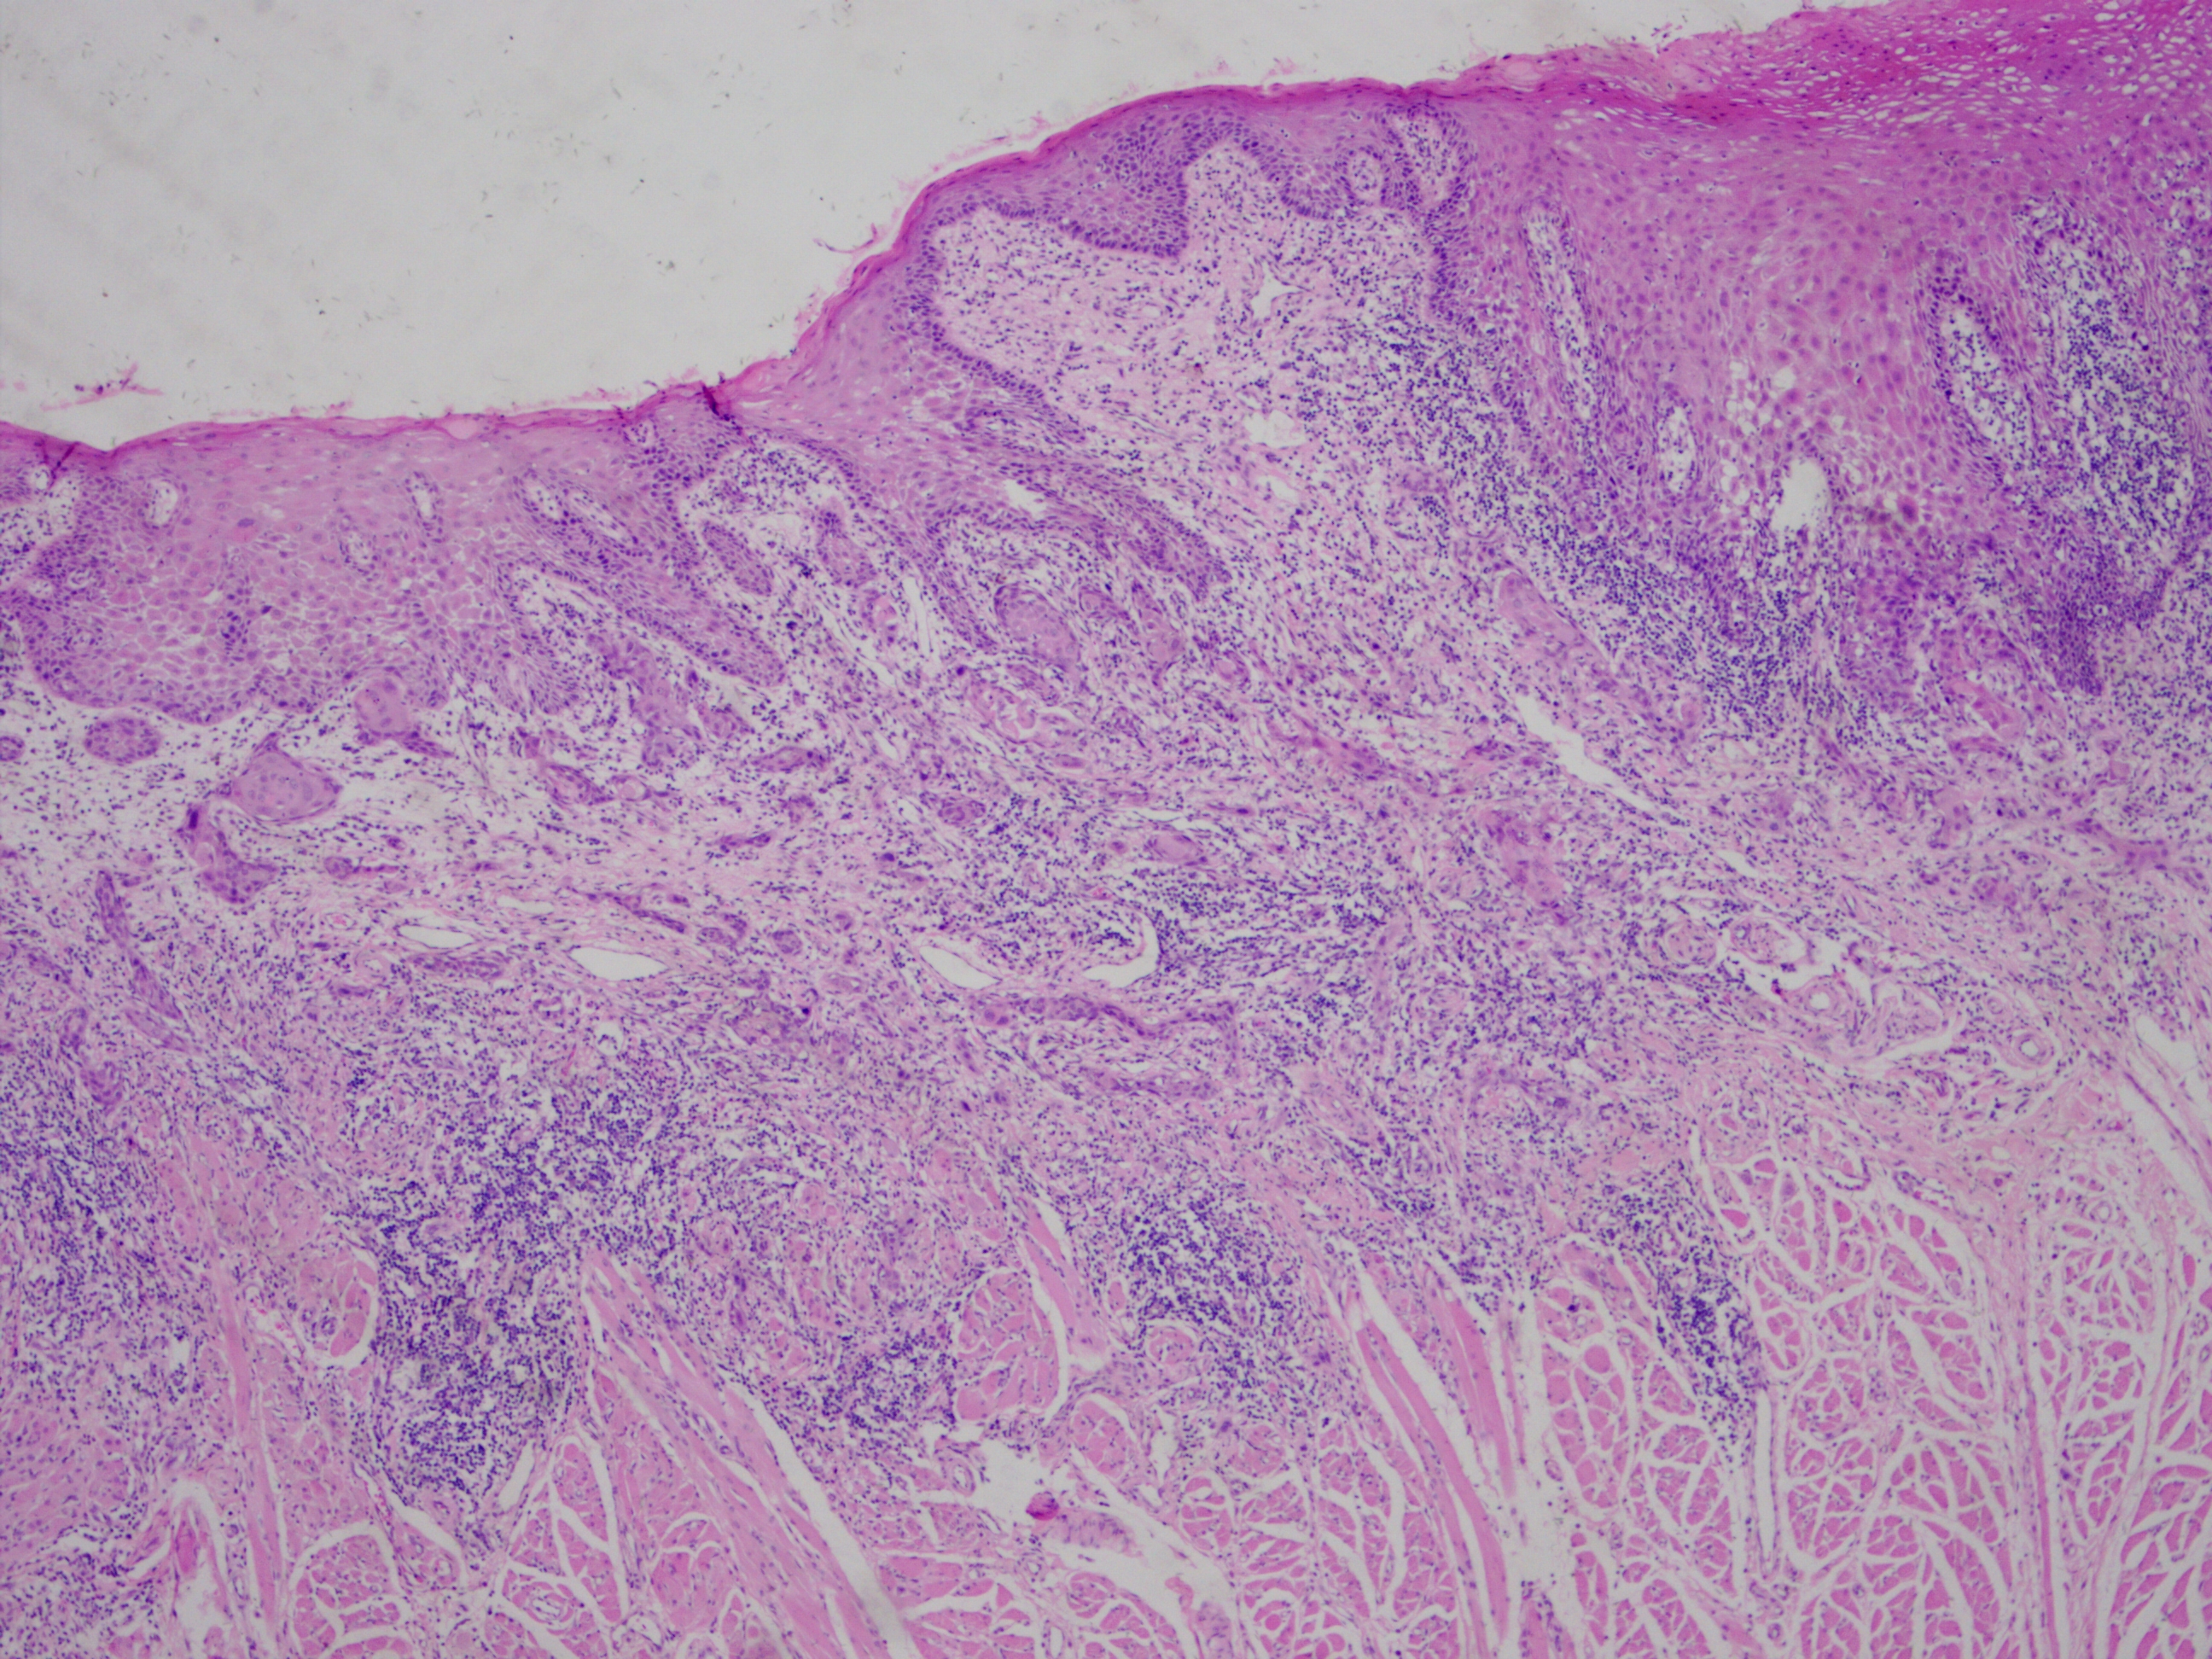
Image 1: H&E stain, total magnification 40×.
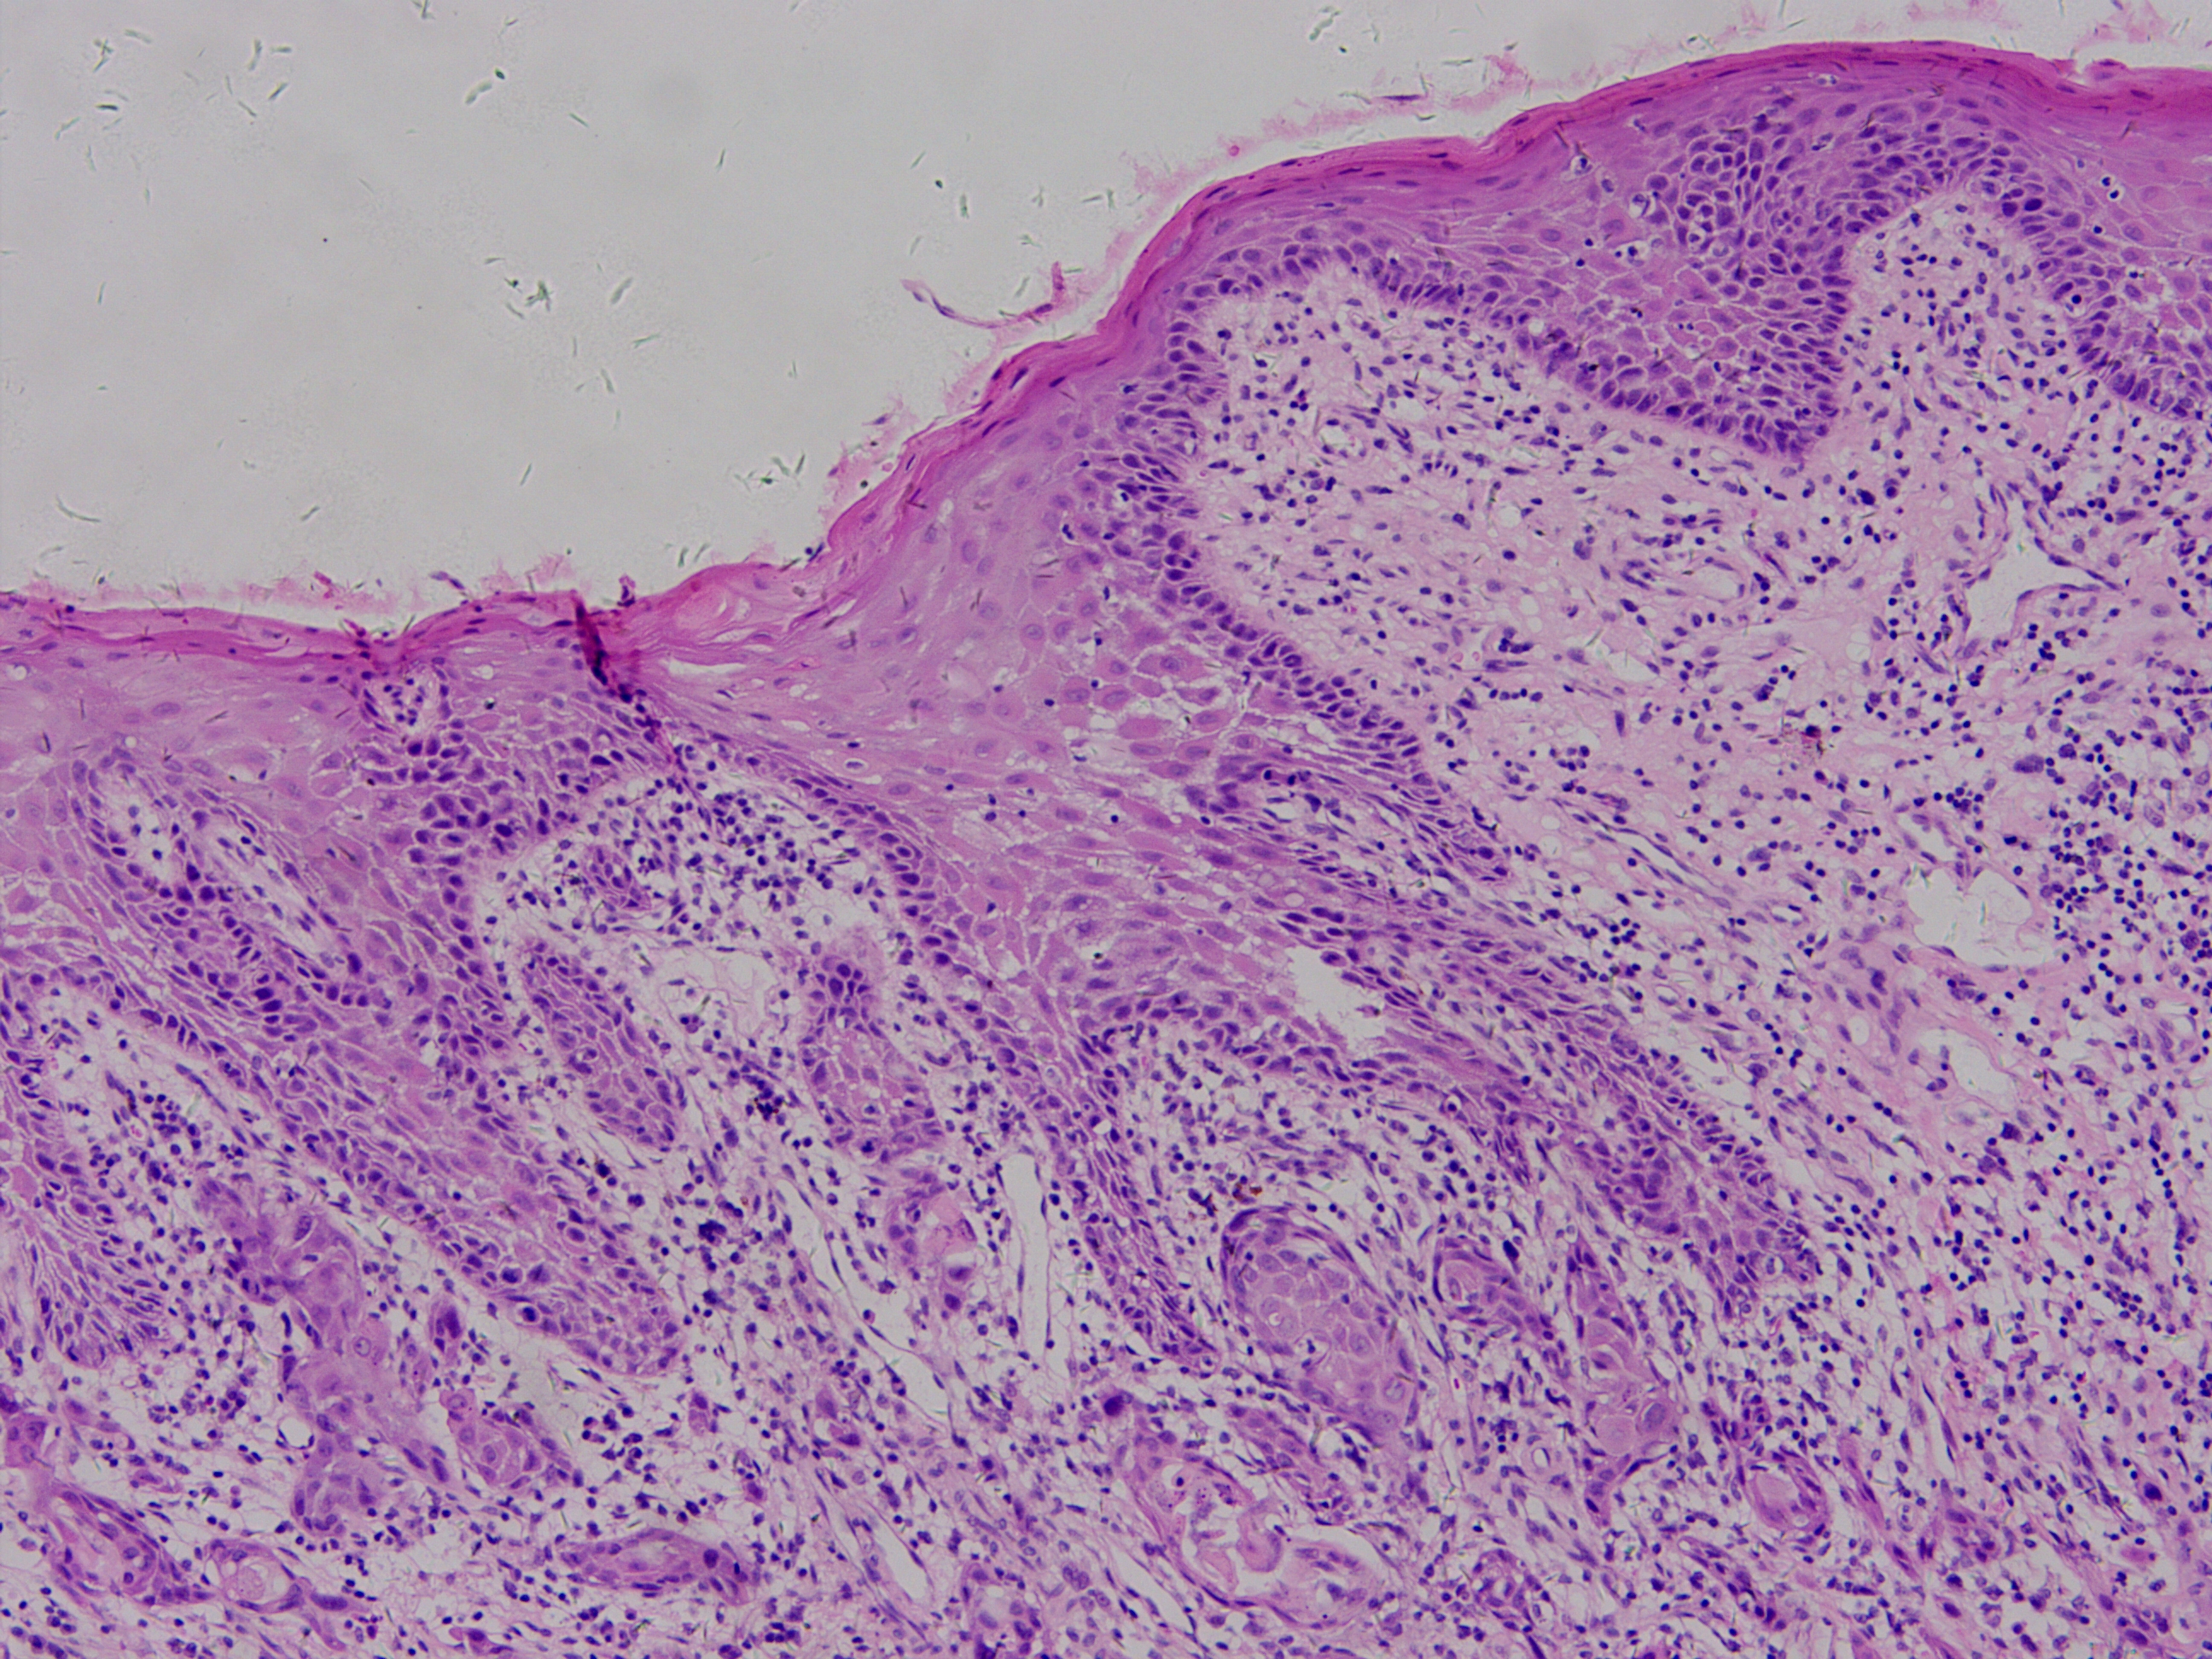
Image 2: H&E stain, total magnification 100×.
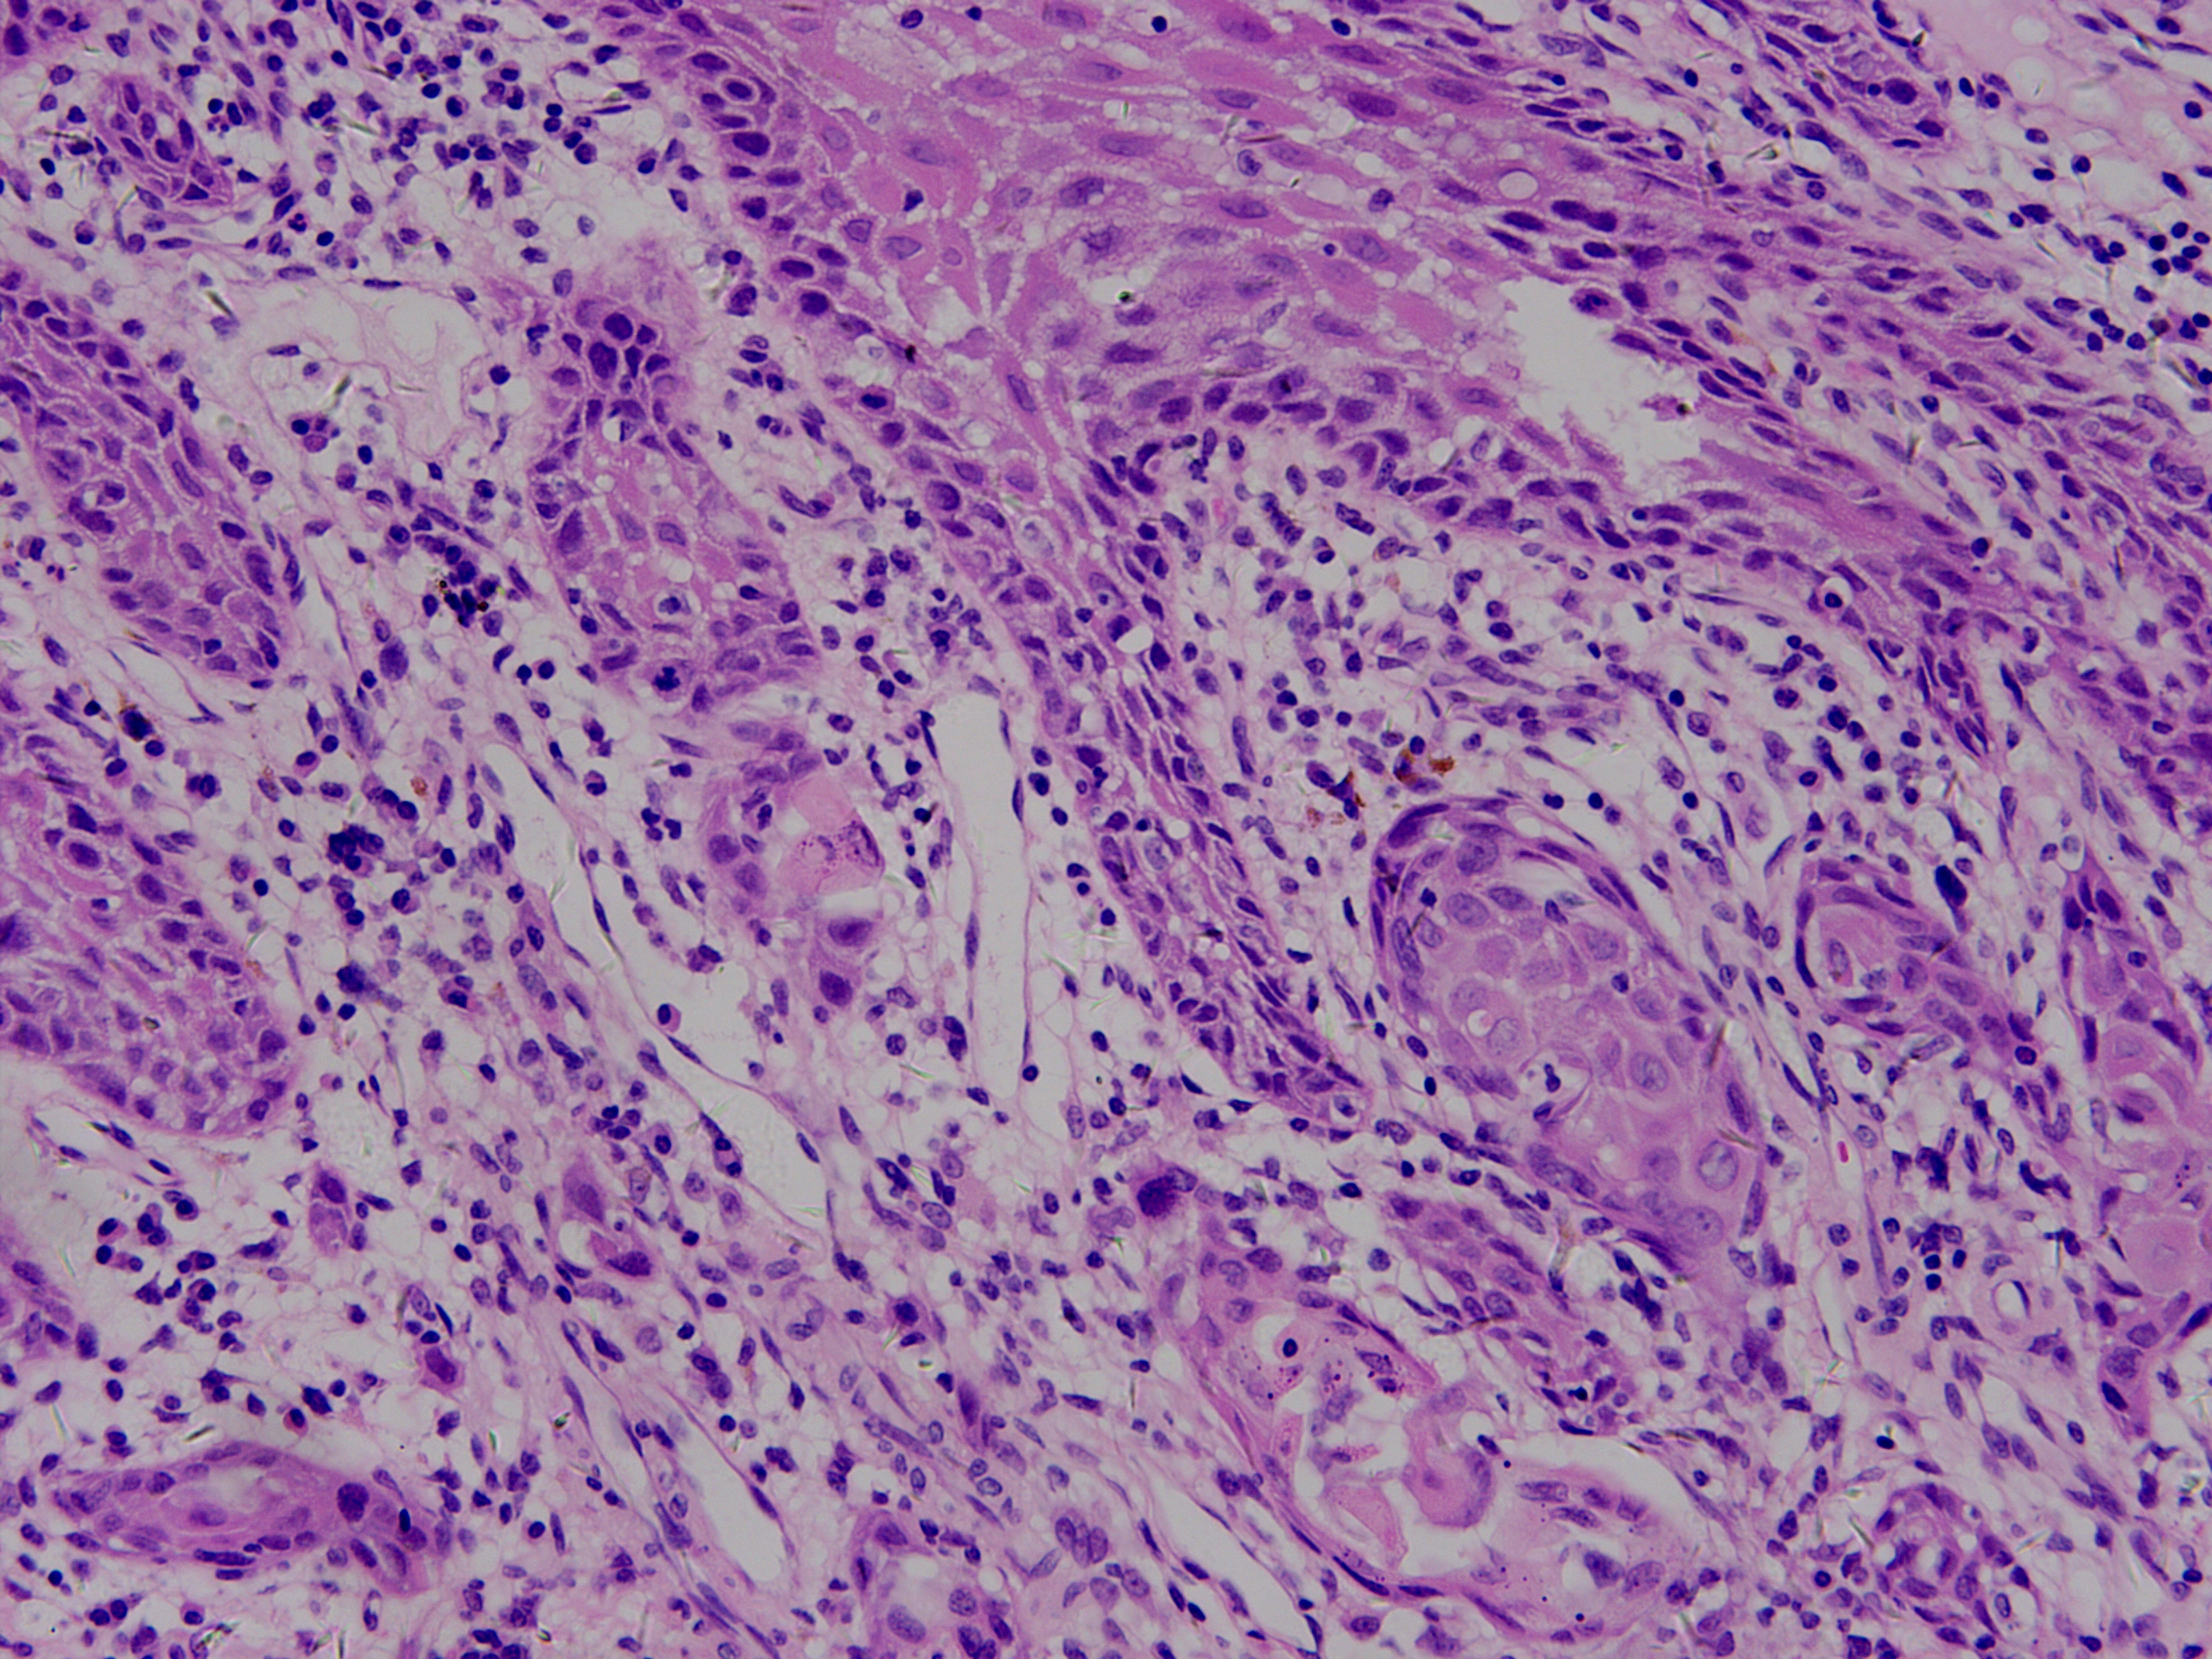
Image 3: H&E stain, total magnification 200×.
Histology of a lesion of the tongue (H&E). The pathologist photographed the lesion.
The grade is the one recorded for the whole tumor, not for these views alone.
The recorded diagnosis is squamous cell carcinoma, moderately differentiated.